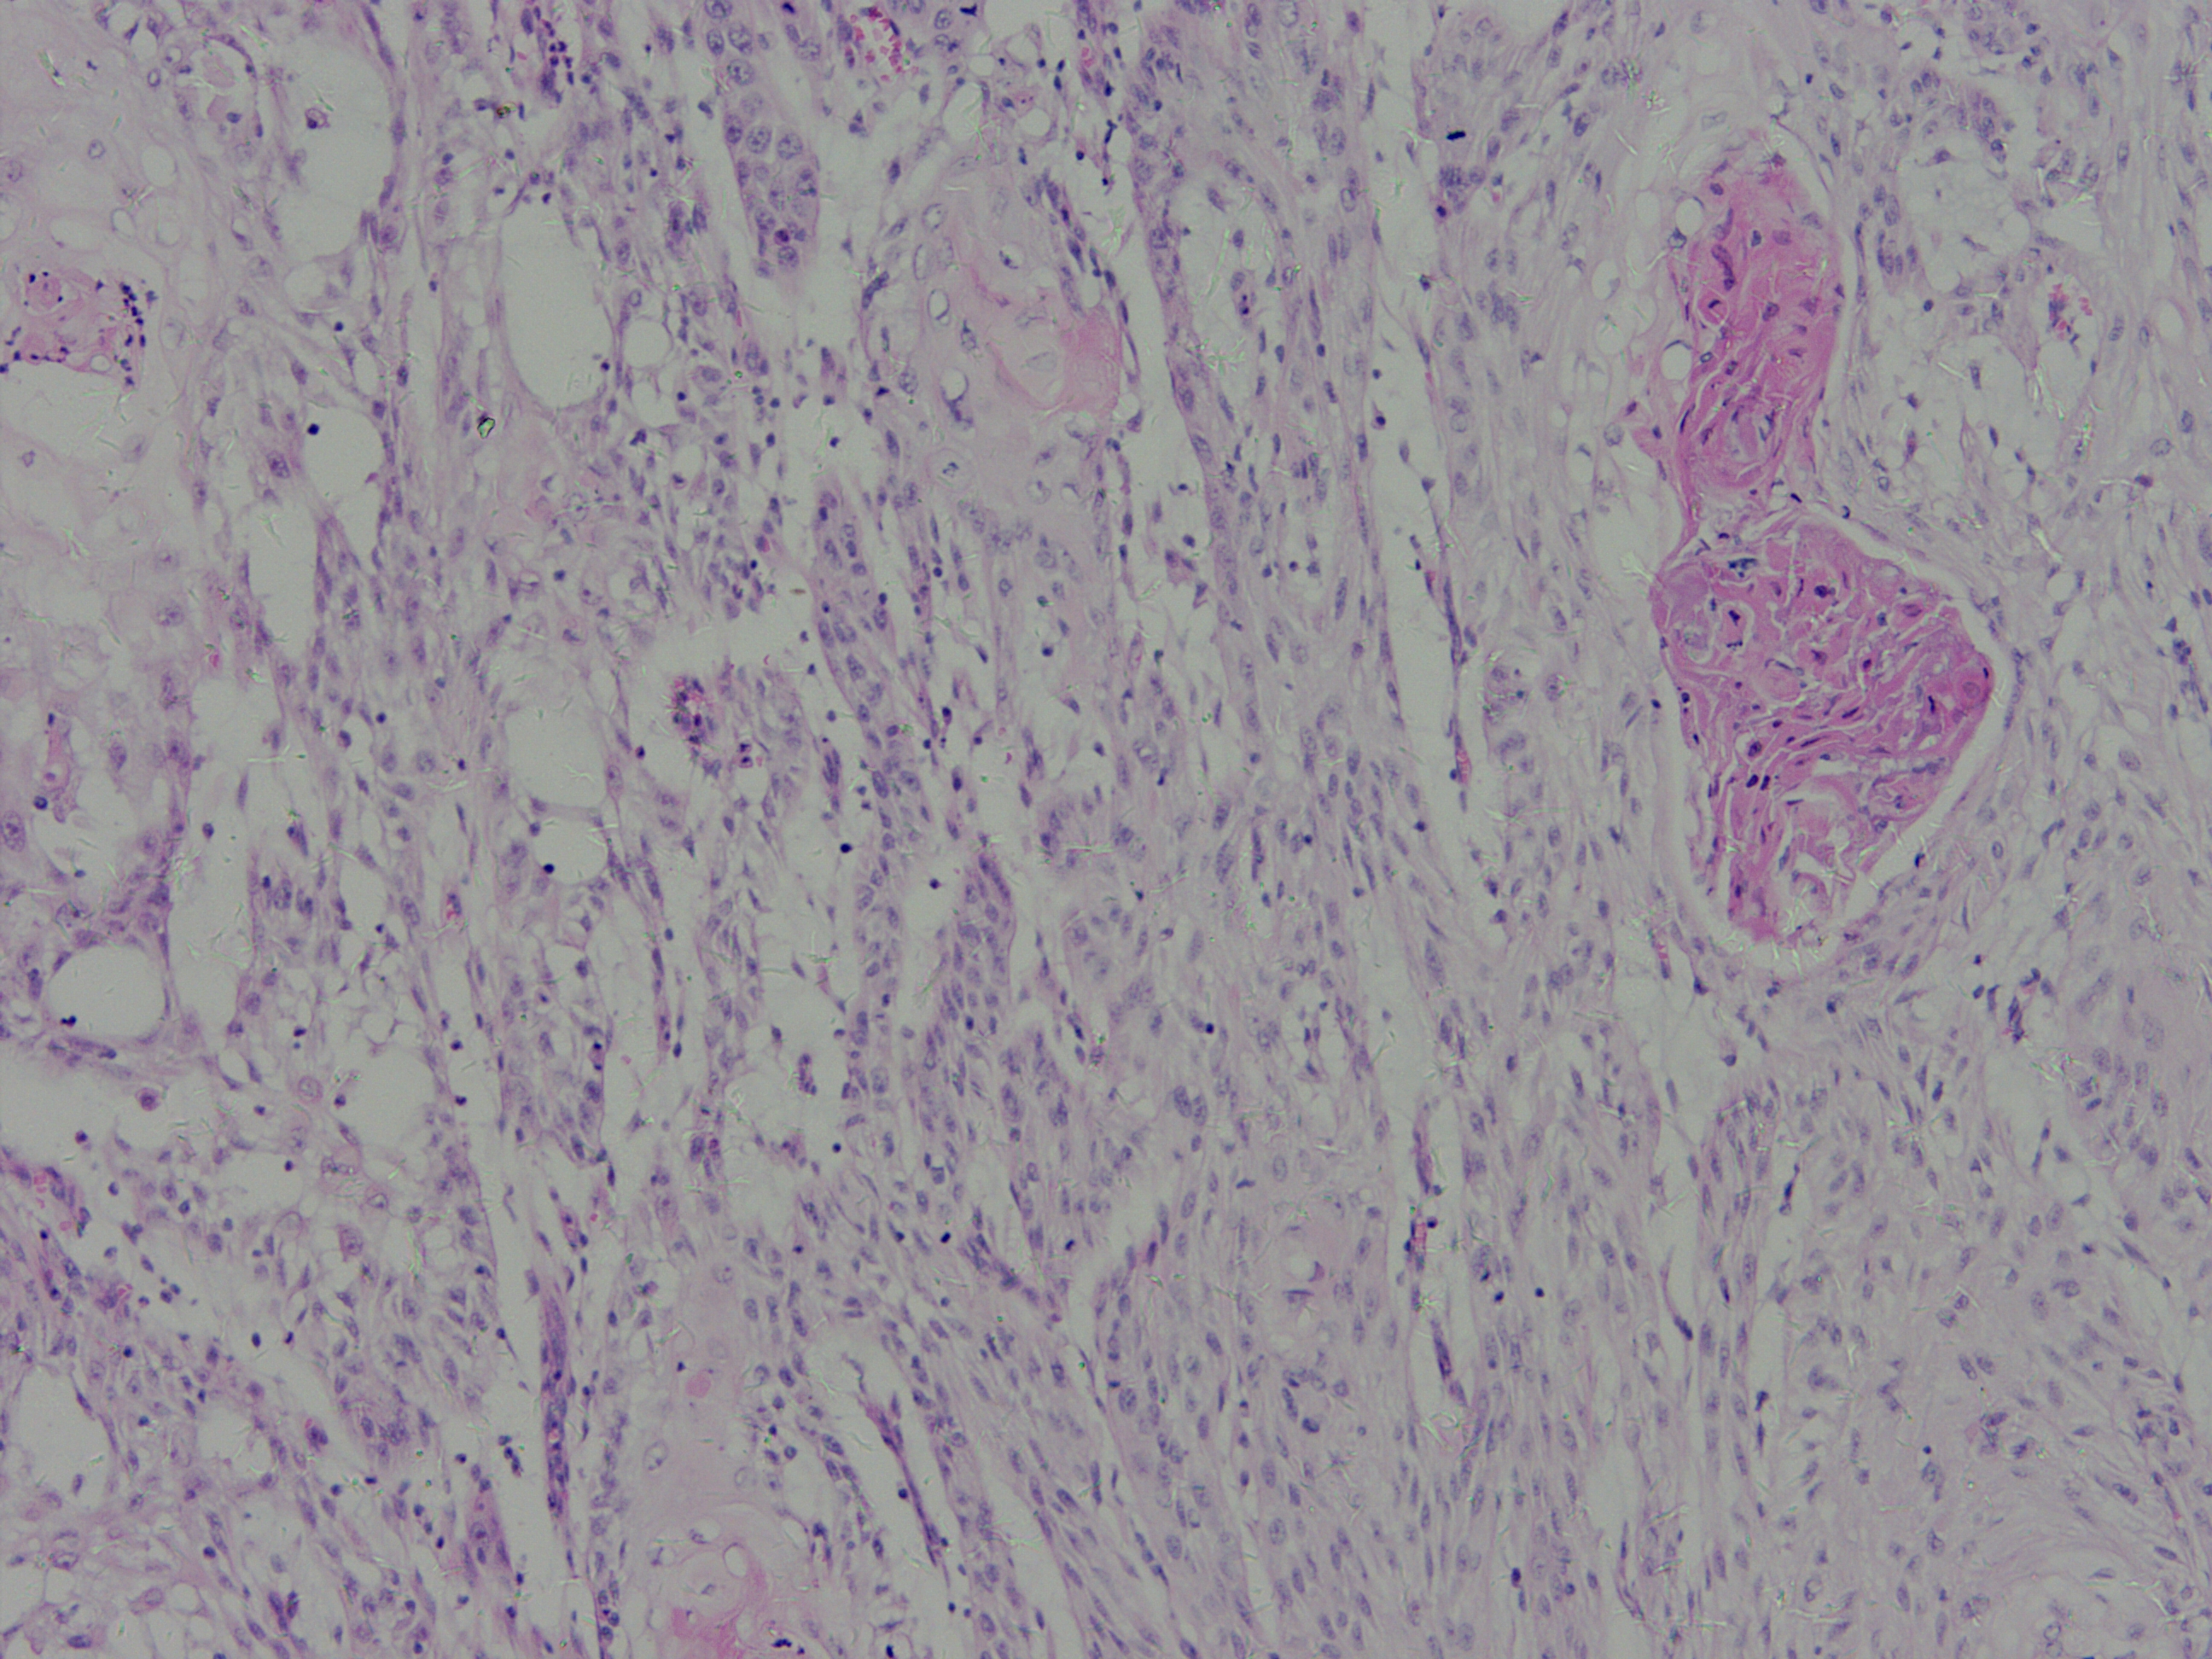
Figure 1. H&E, 10x objective.
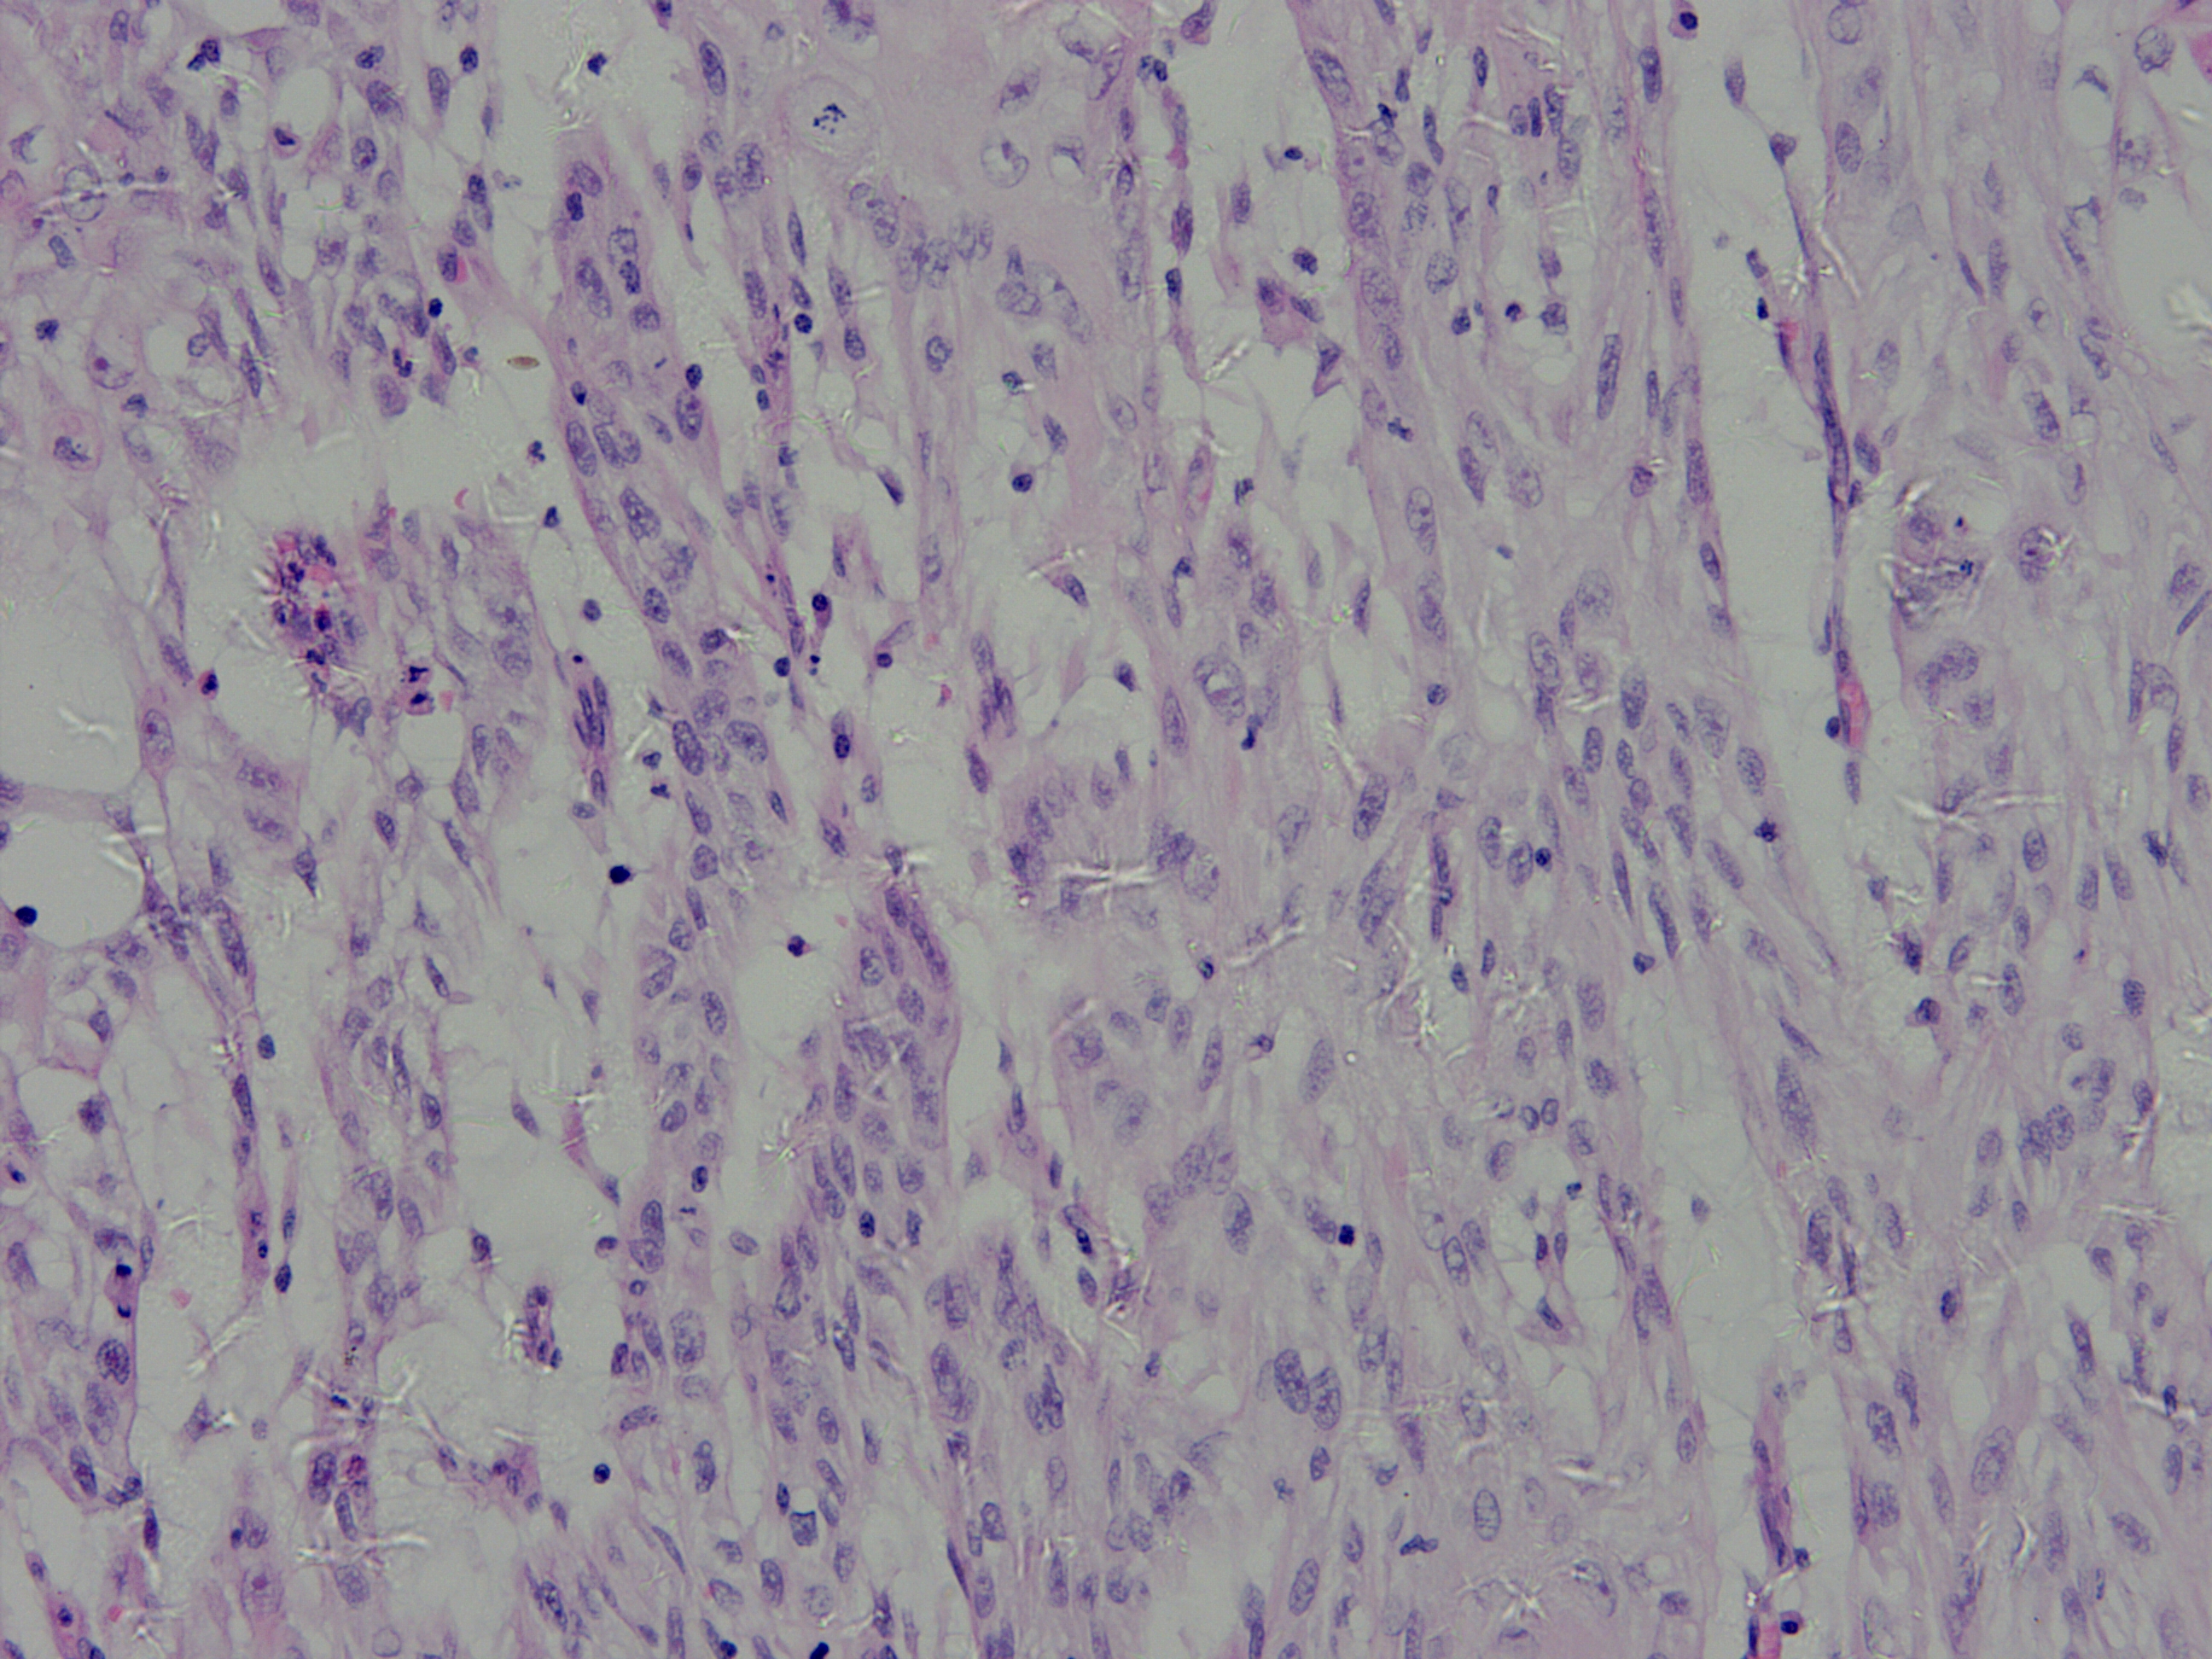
Figure 2. H&E, 20x objective.
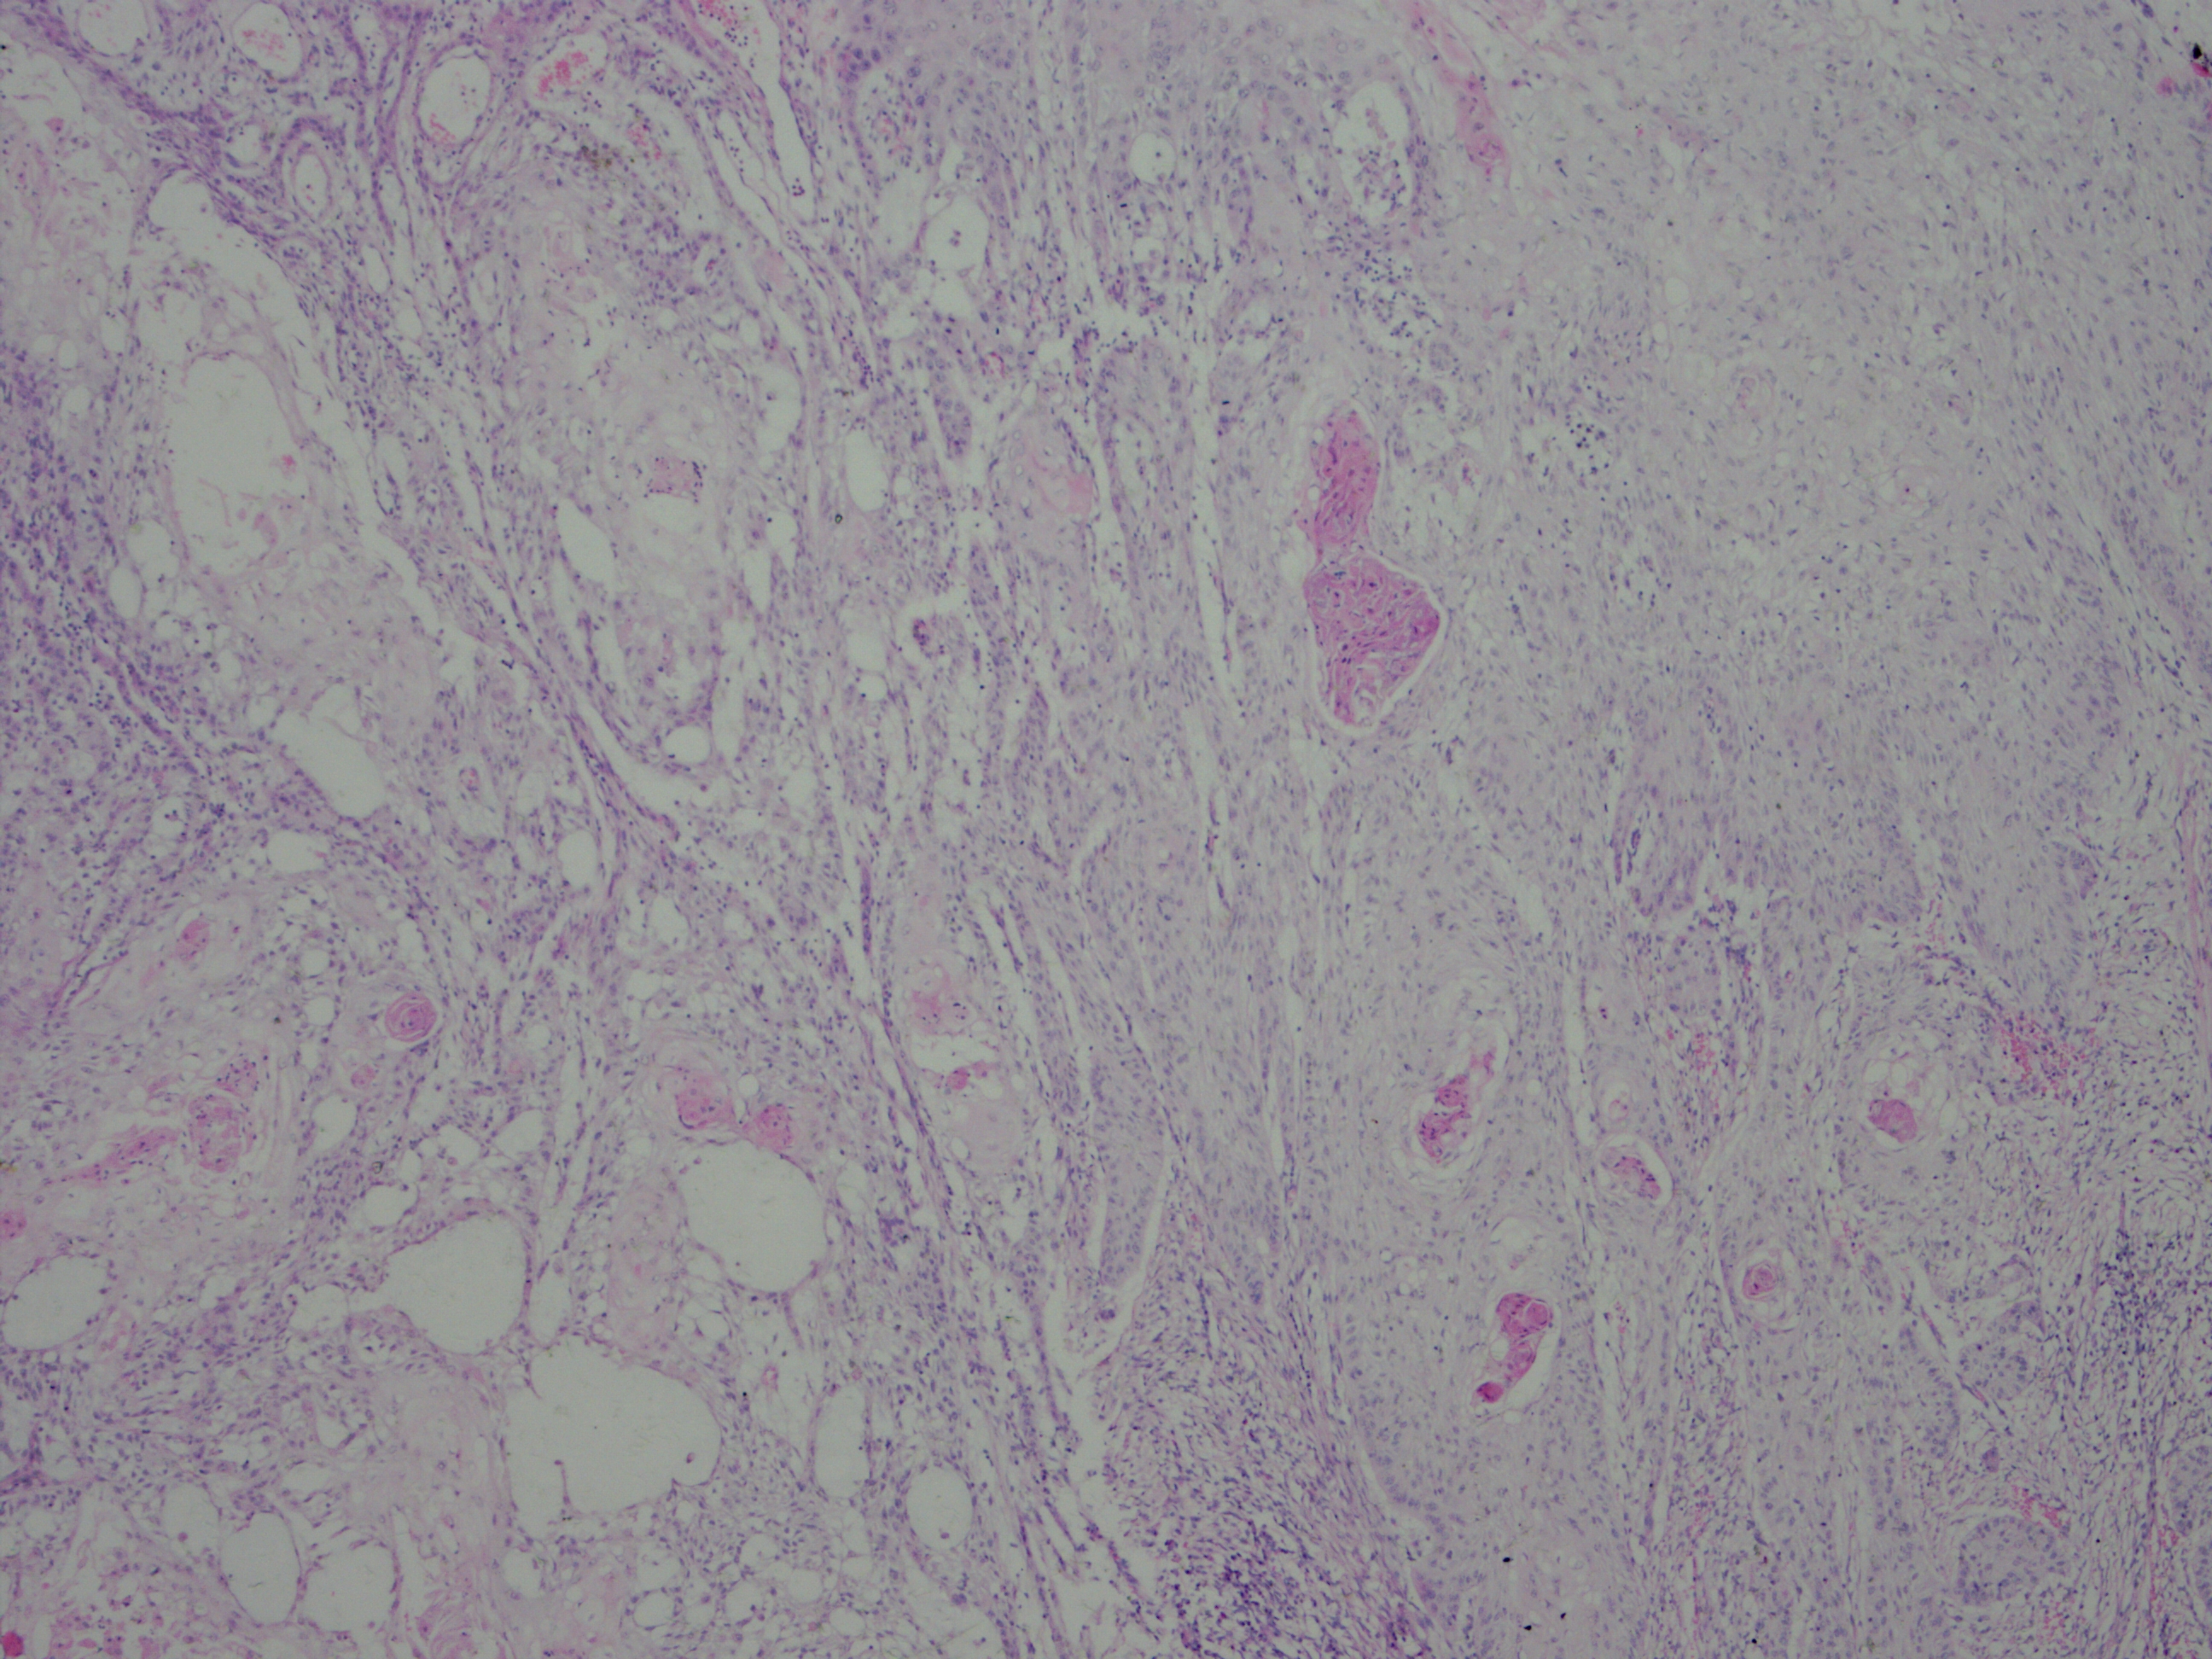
Figure 3. H&E, 4x objective.
H&E-stained tissue from a patient who had surgery for a lesion of the gingiva or jaw. The photos show the central part of the tumor.
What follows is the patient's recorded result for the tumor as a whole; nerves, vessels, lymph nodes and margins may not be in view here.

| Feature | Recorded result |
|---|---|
| Diagnosis | oral squamous cell carcinoma |
| Differentiation | well differentiated |
| Perineural invasion (PNI) | none recorded |
| Intravascular tumor emboli | none recorded |
| Lymph node metastasis | none recorded |
| Resection margin | clear of tumor |